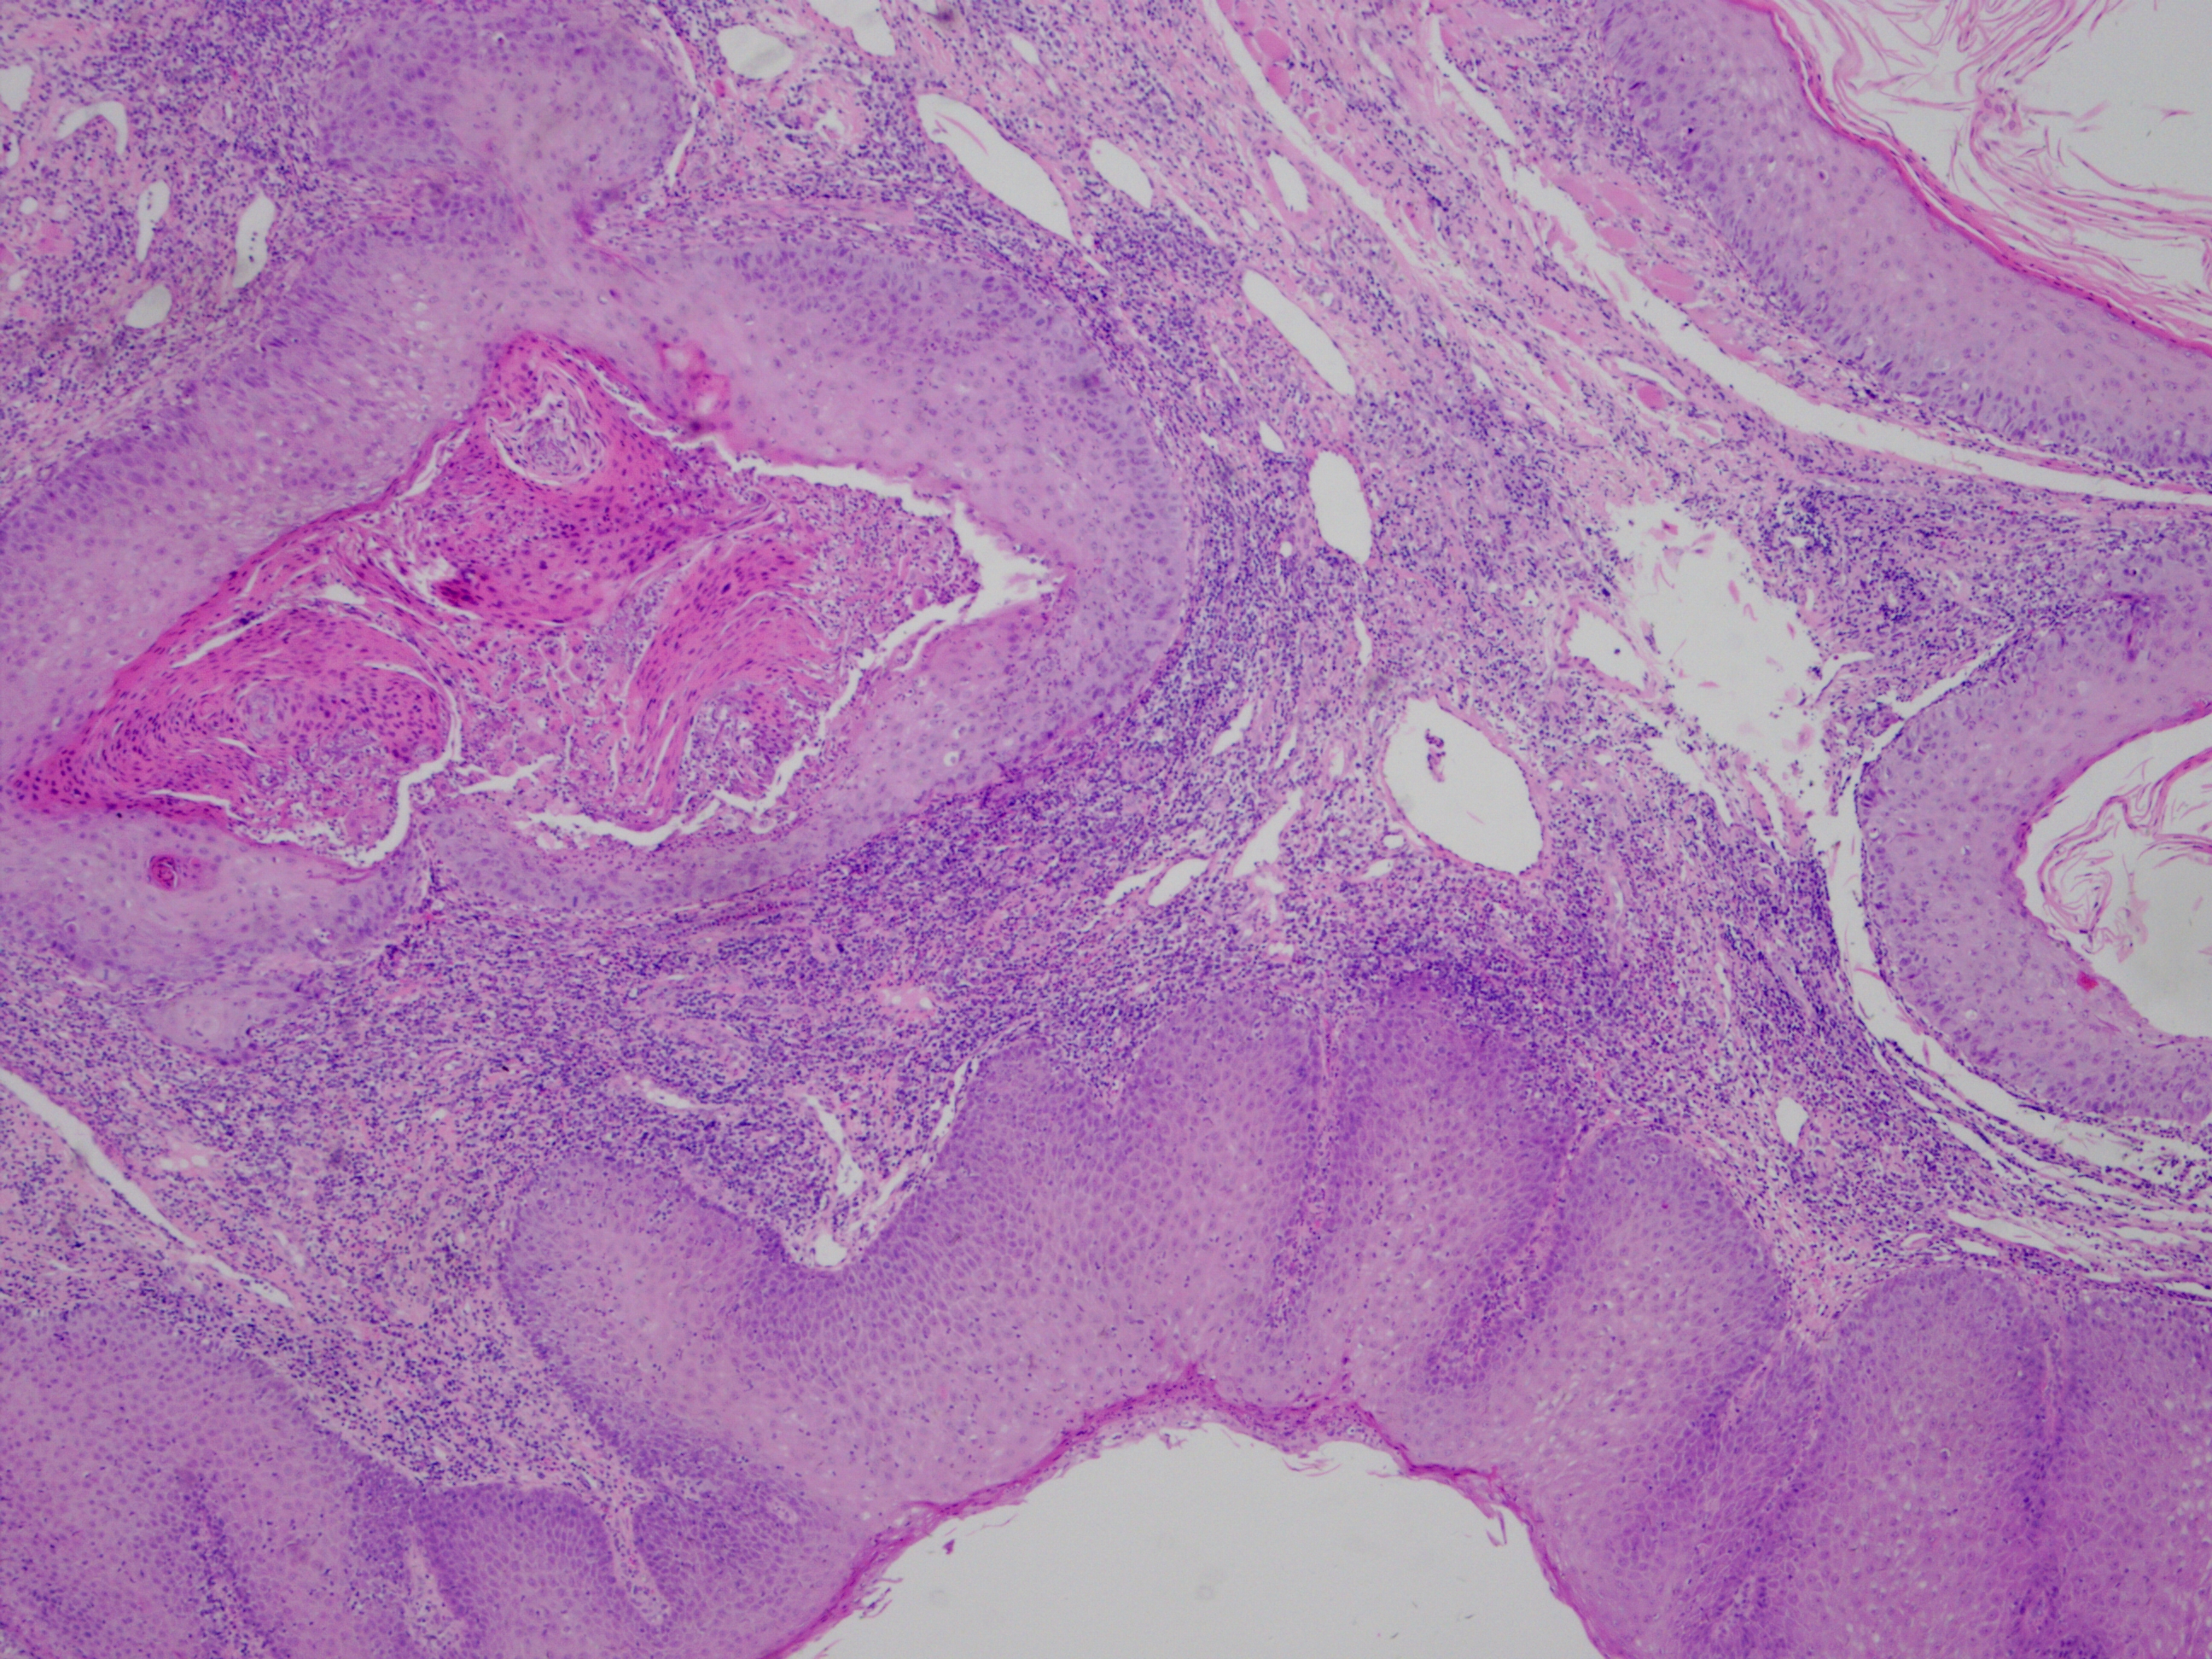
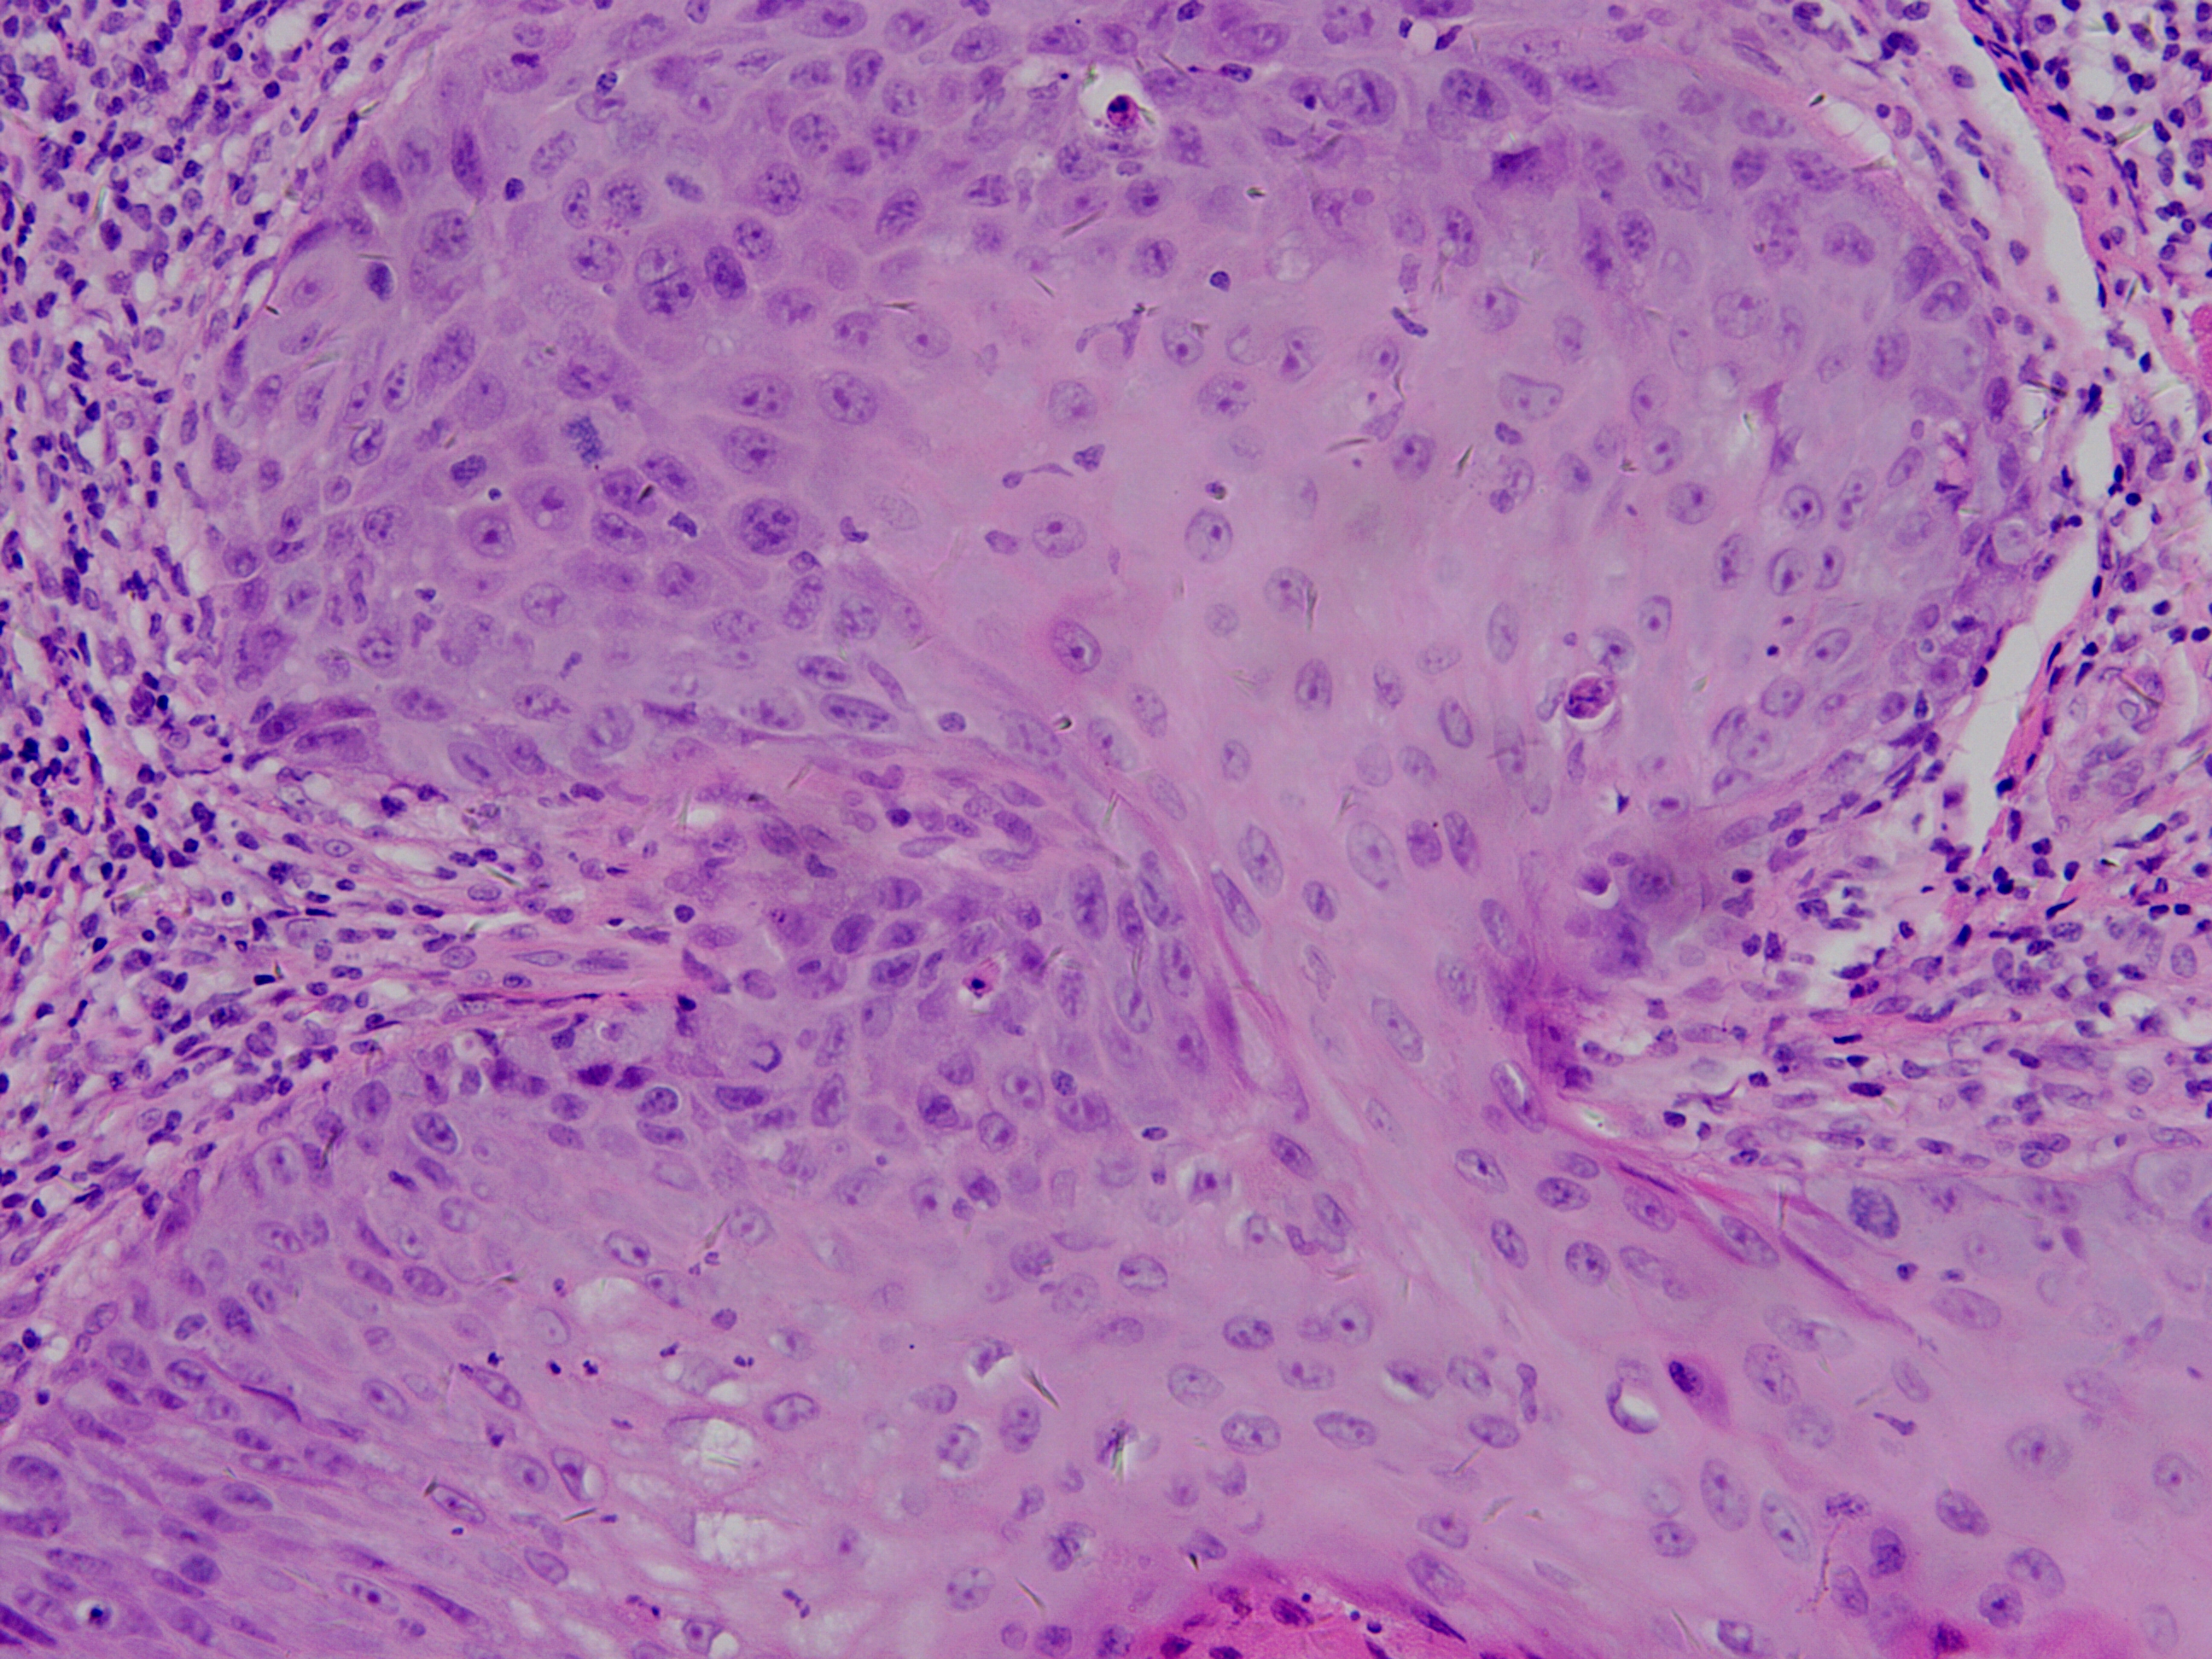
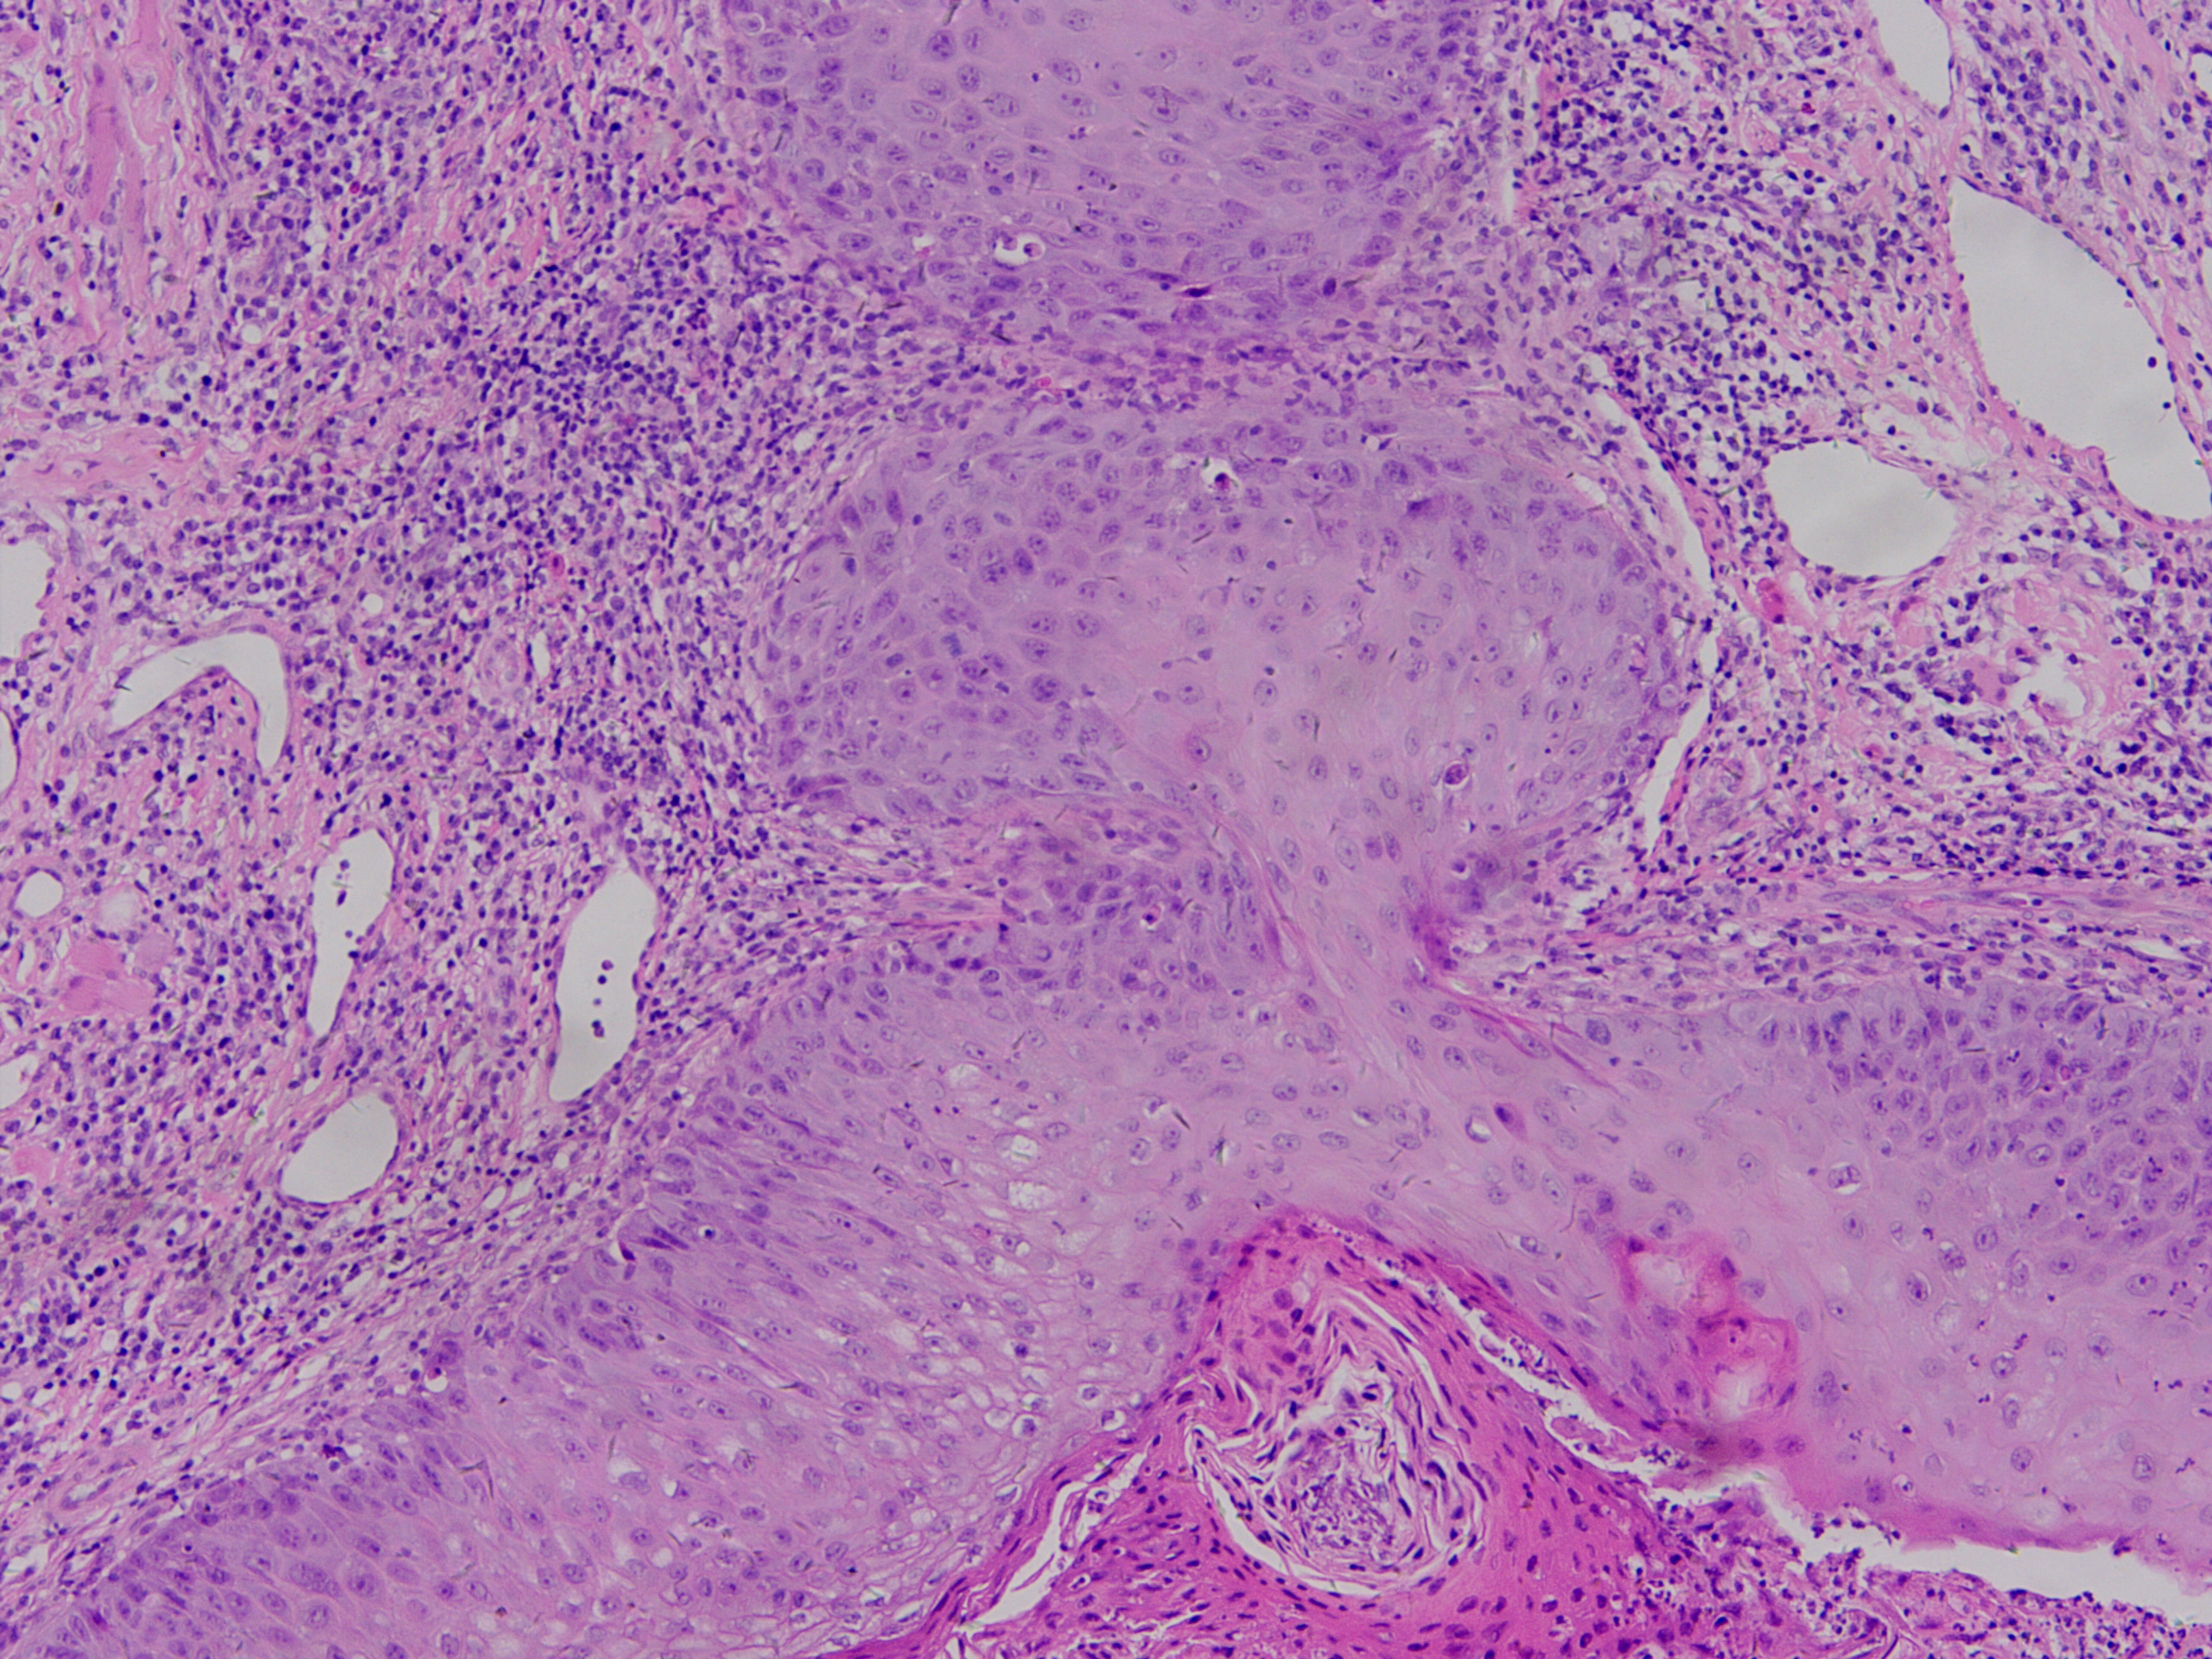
Histology of a lesion of the tongue (H&E). The pathologist photographed the tumor at total magnifications of 40×, 200× and 100×, in that order.
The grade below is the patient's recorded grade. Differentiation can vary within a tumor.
{"diagnosis": "oral squamous cell carcinoma", "differentiation": "well differentiated"}